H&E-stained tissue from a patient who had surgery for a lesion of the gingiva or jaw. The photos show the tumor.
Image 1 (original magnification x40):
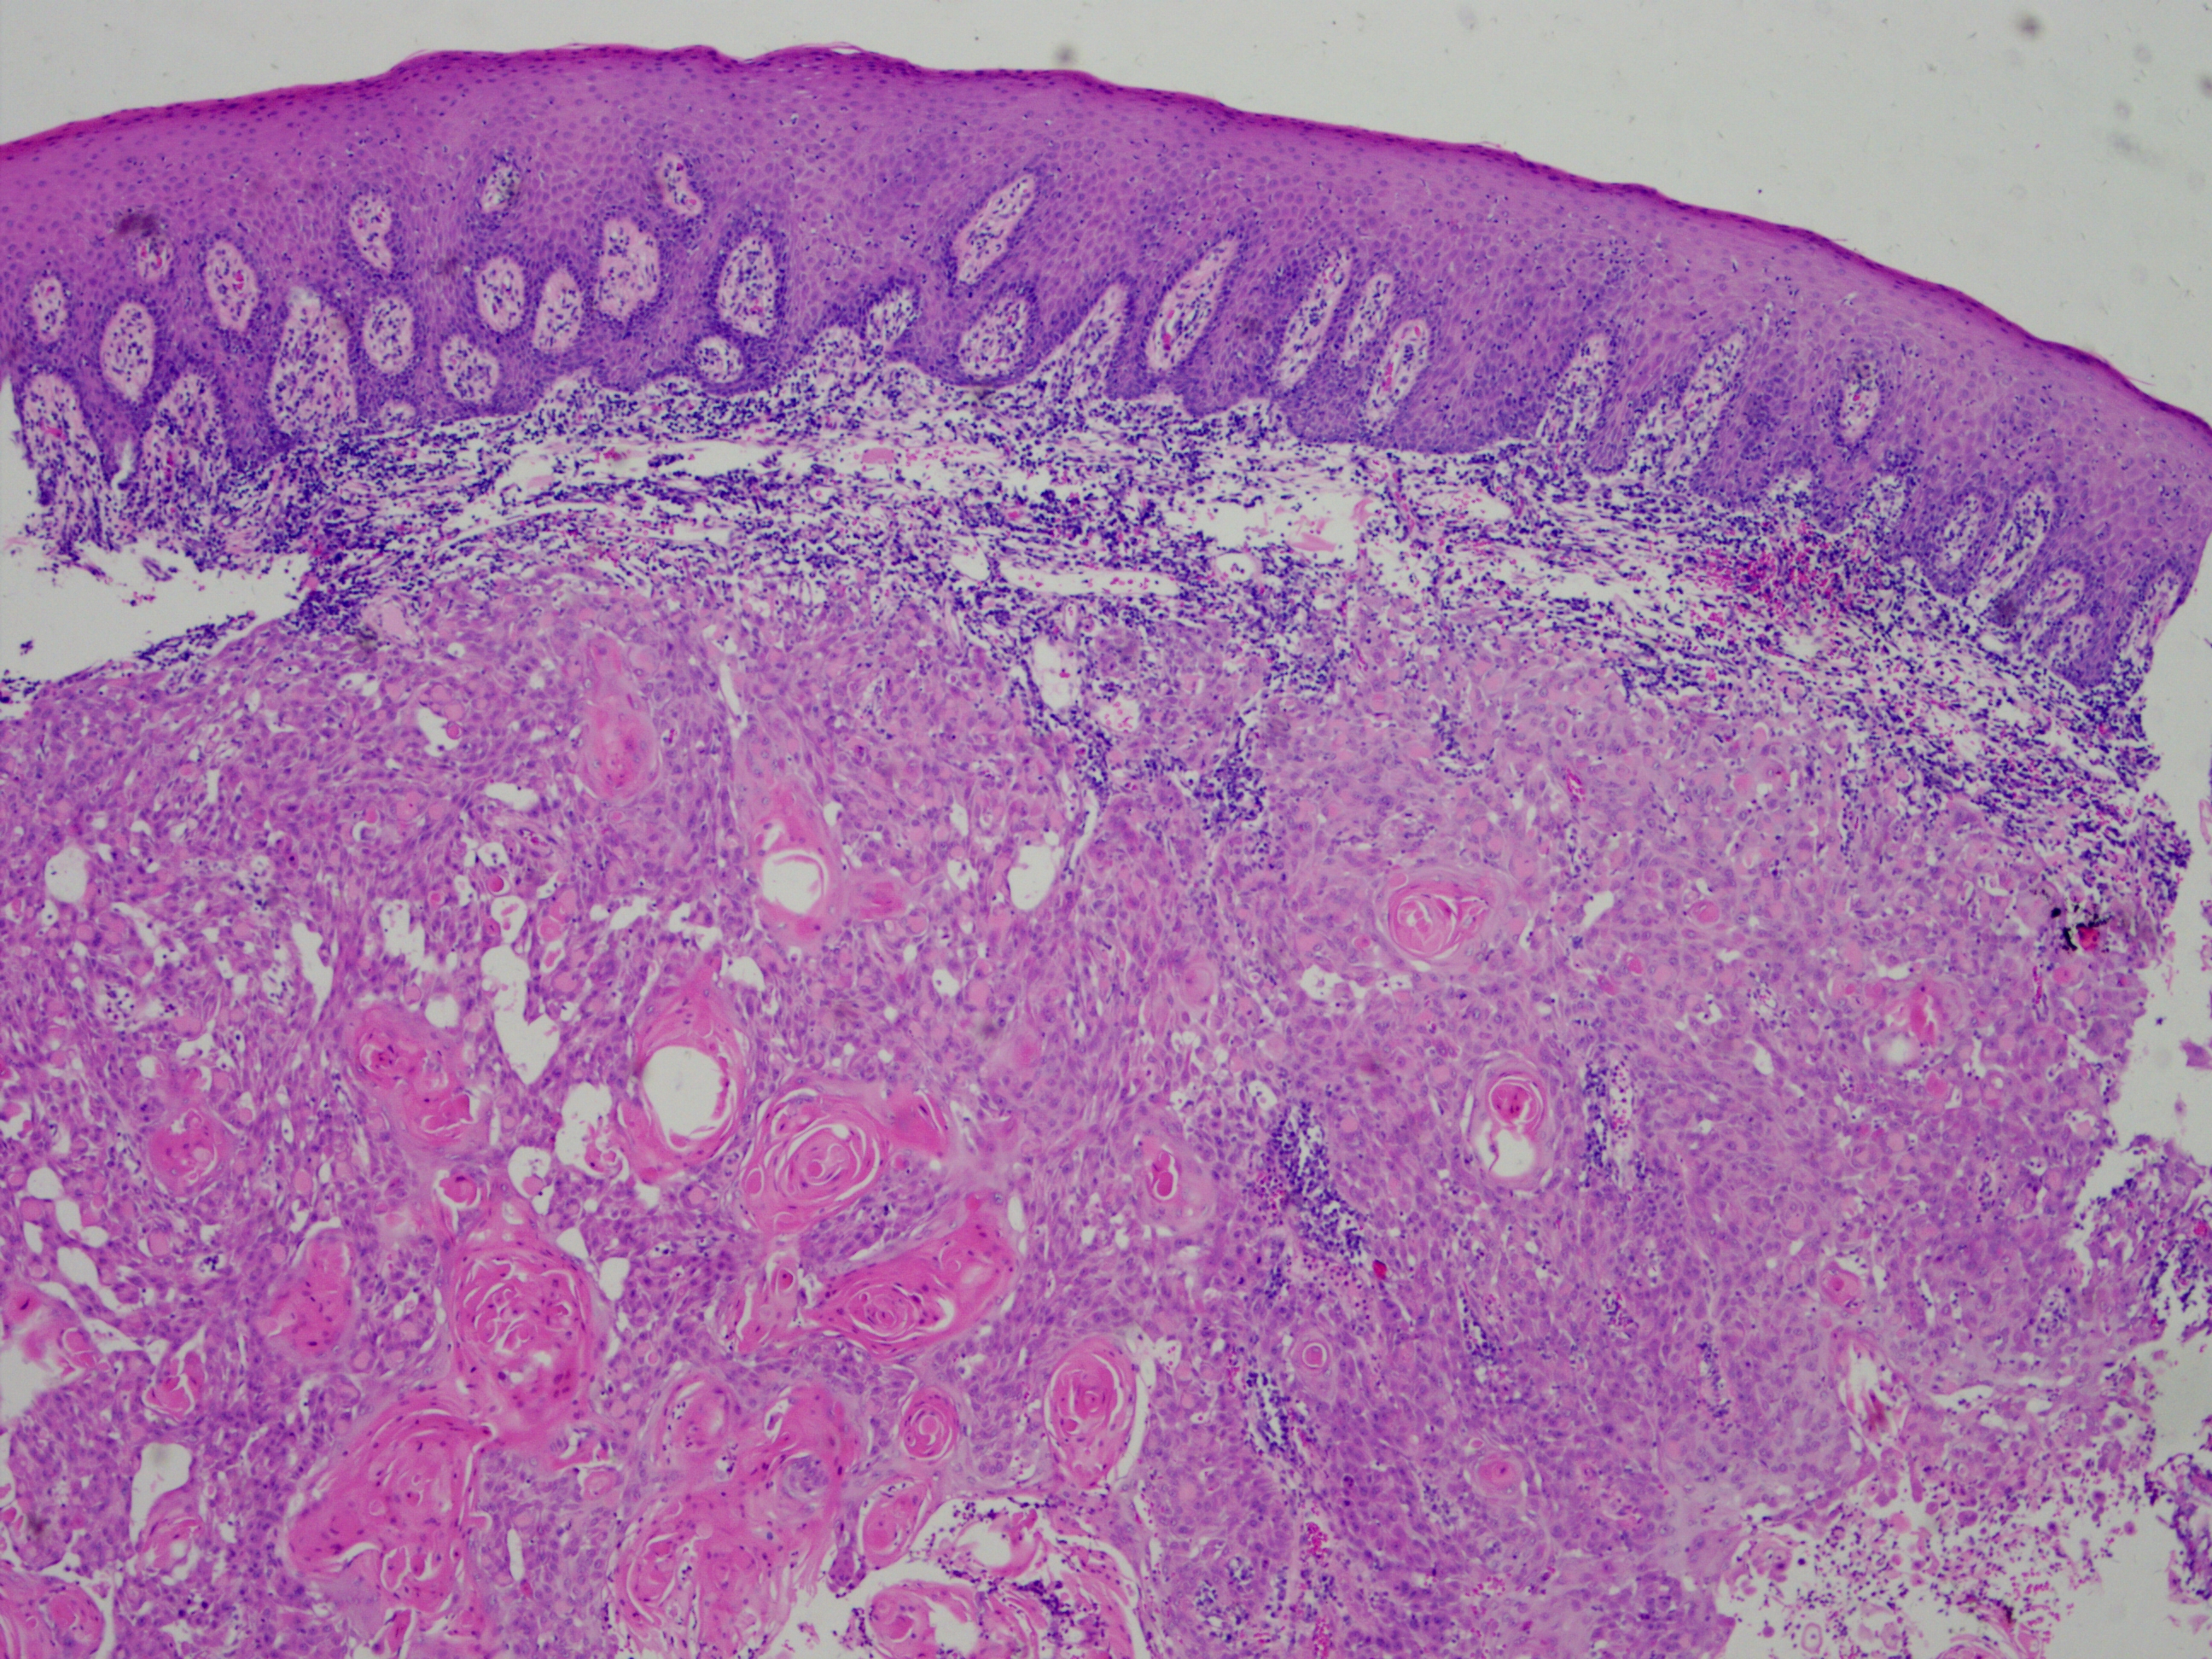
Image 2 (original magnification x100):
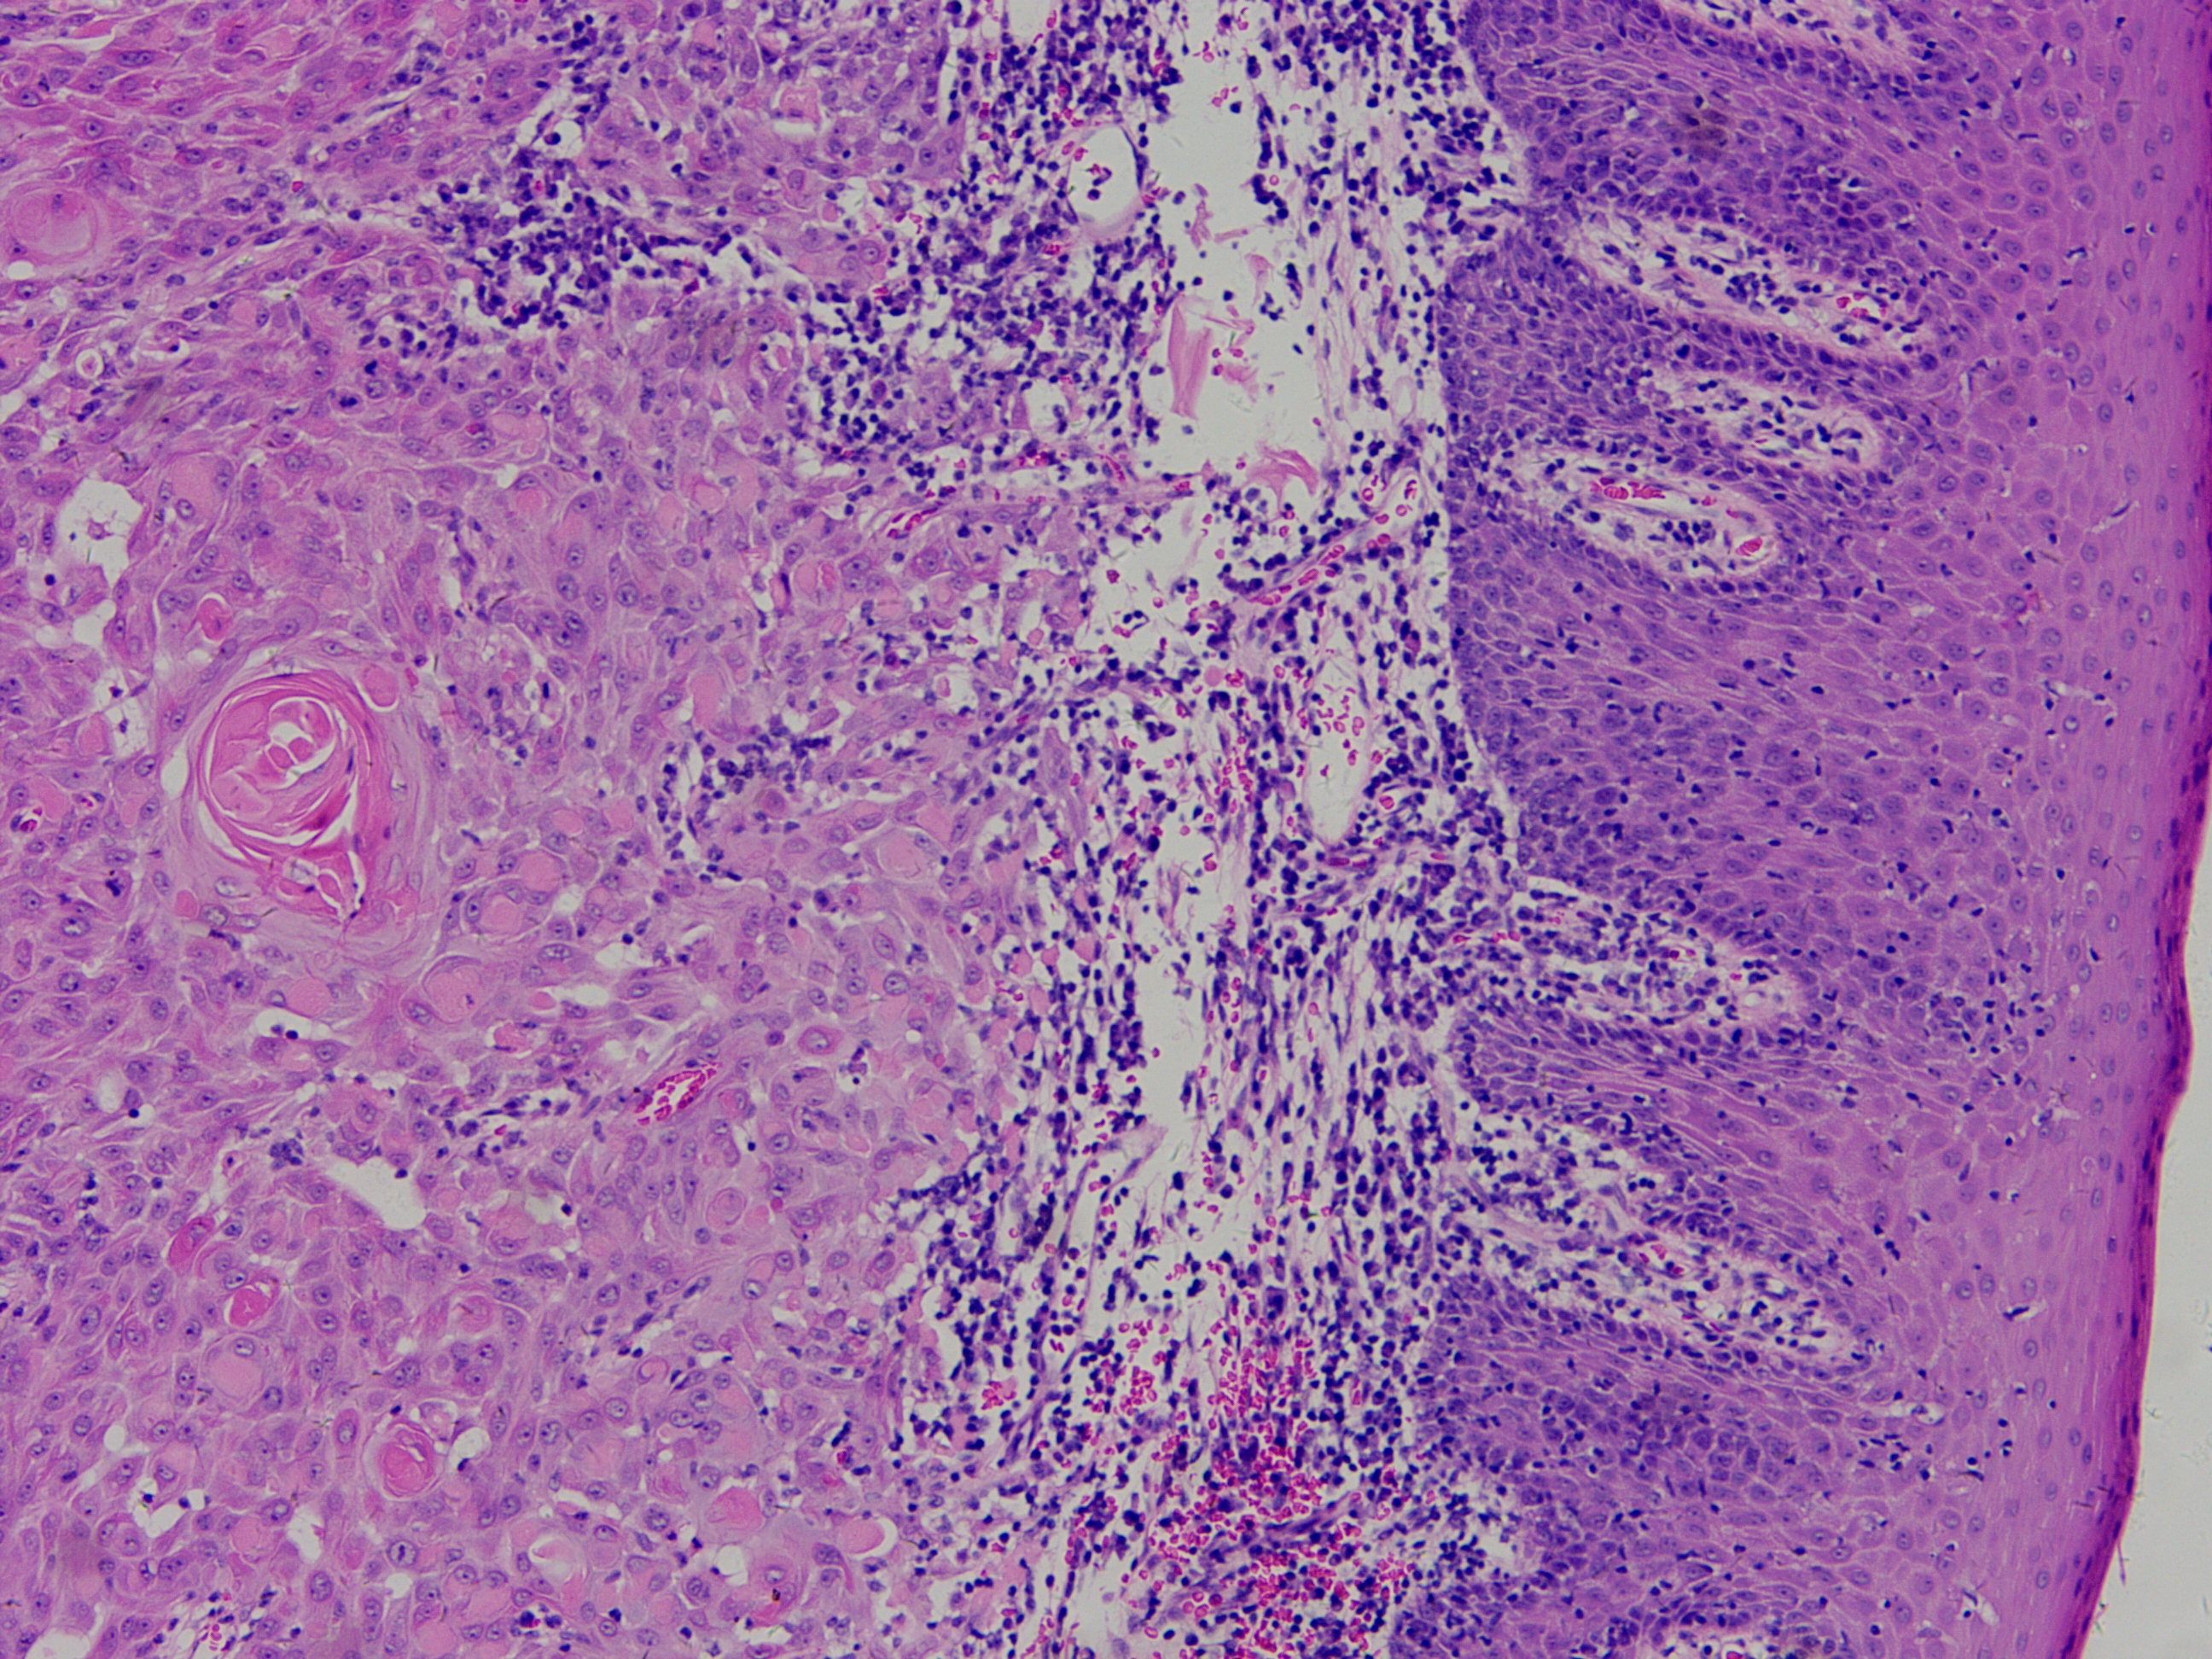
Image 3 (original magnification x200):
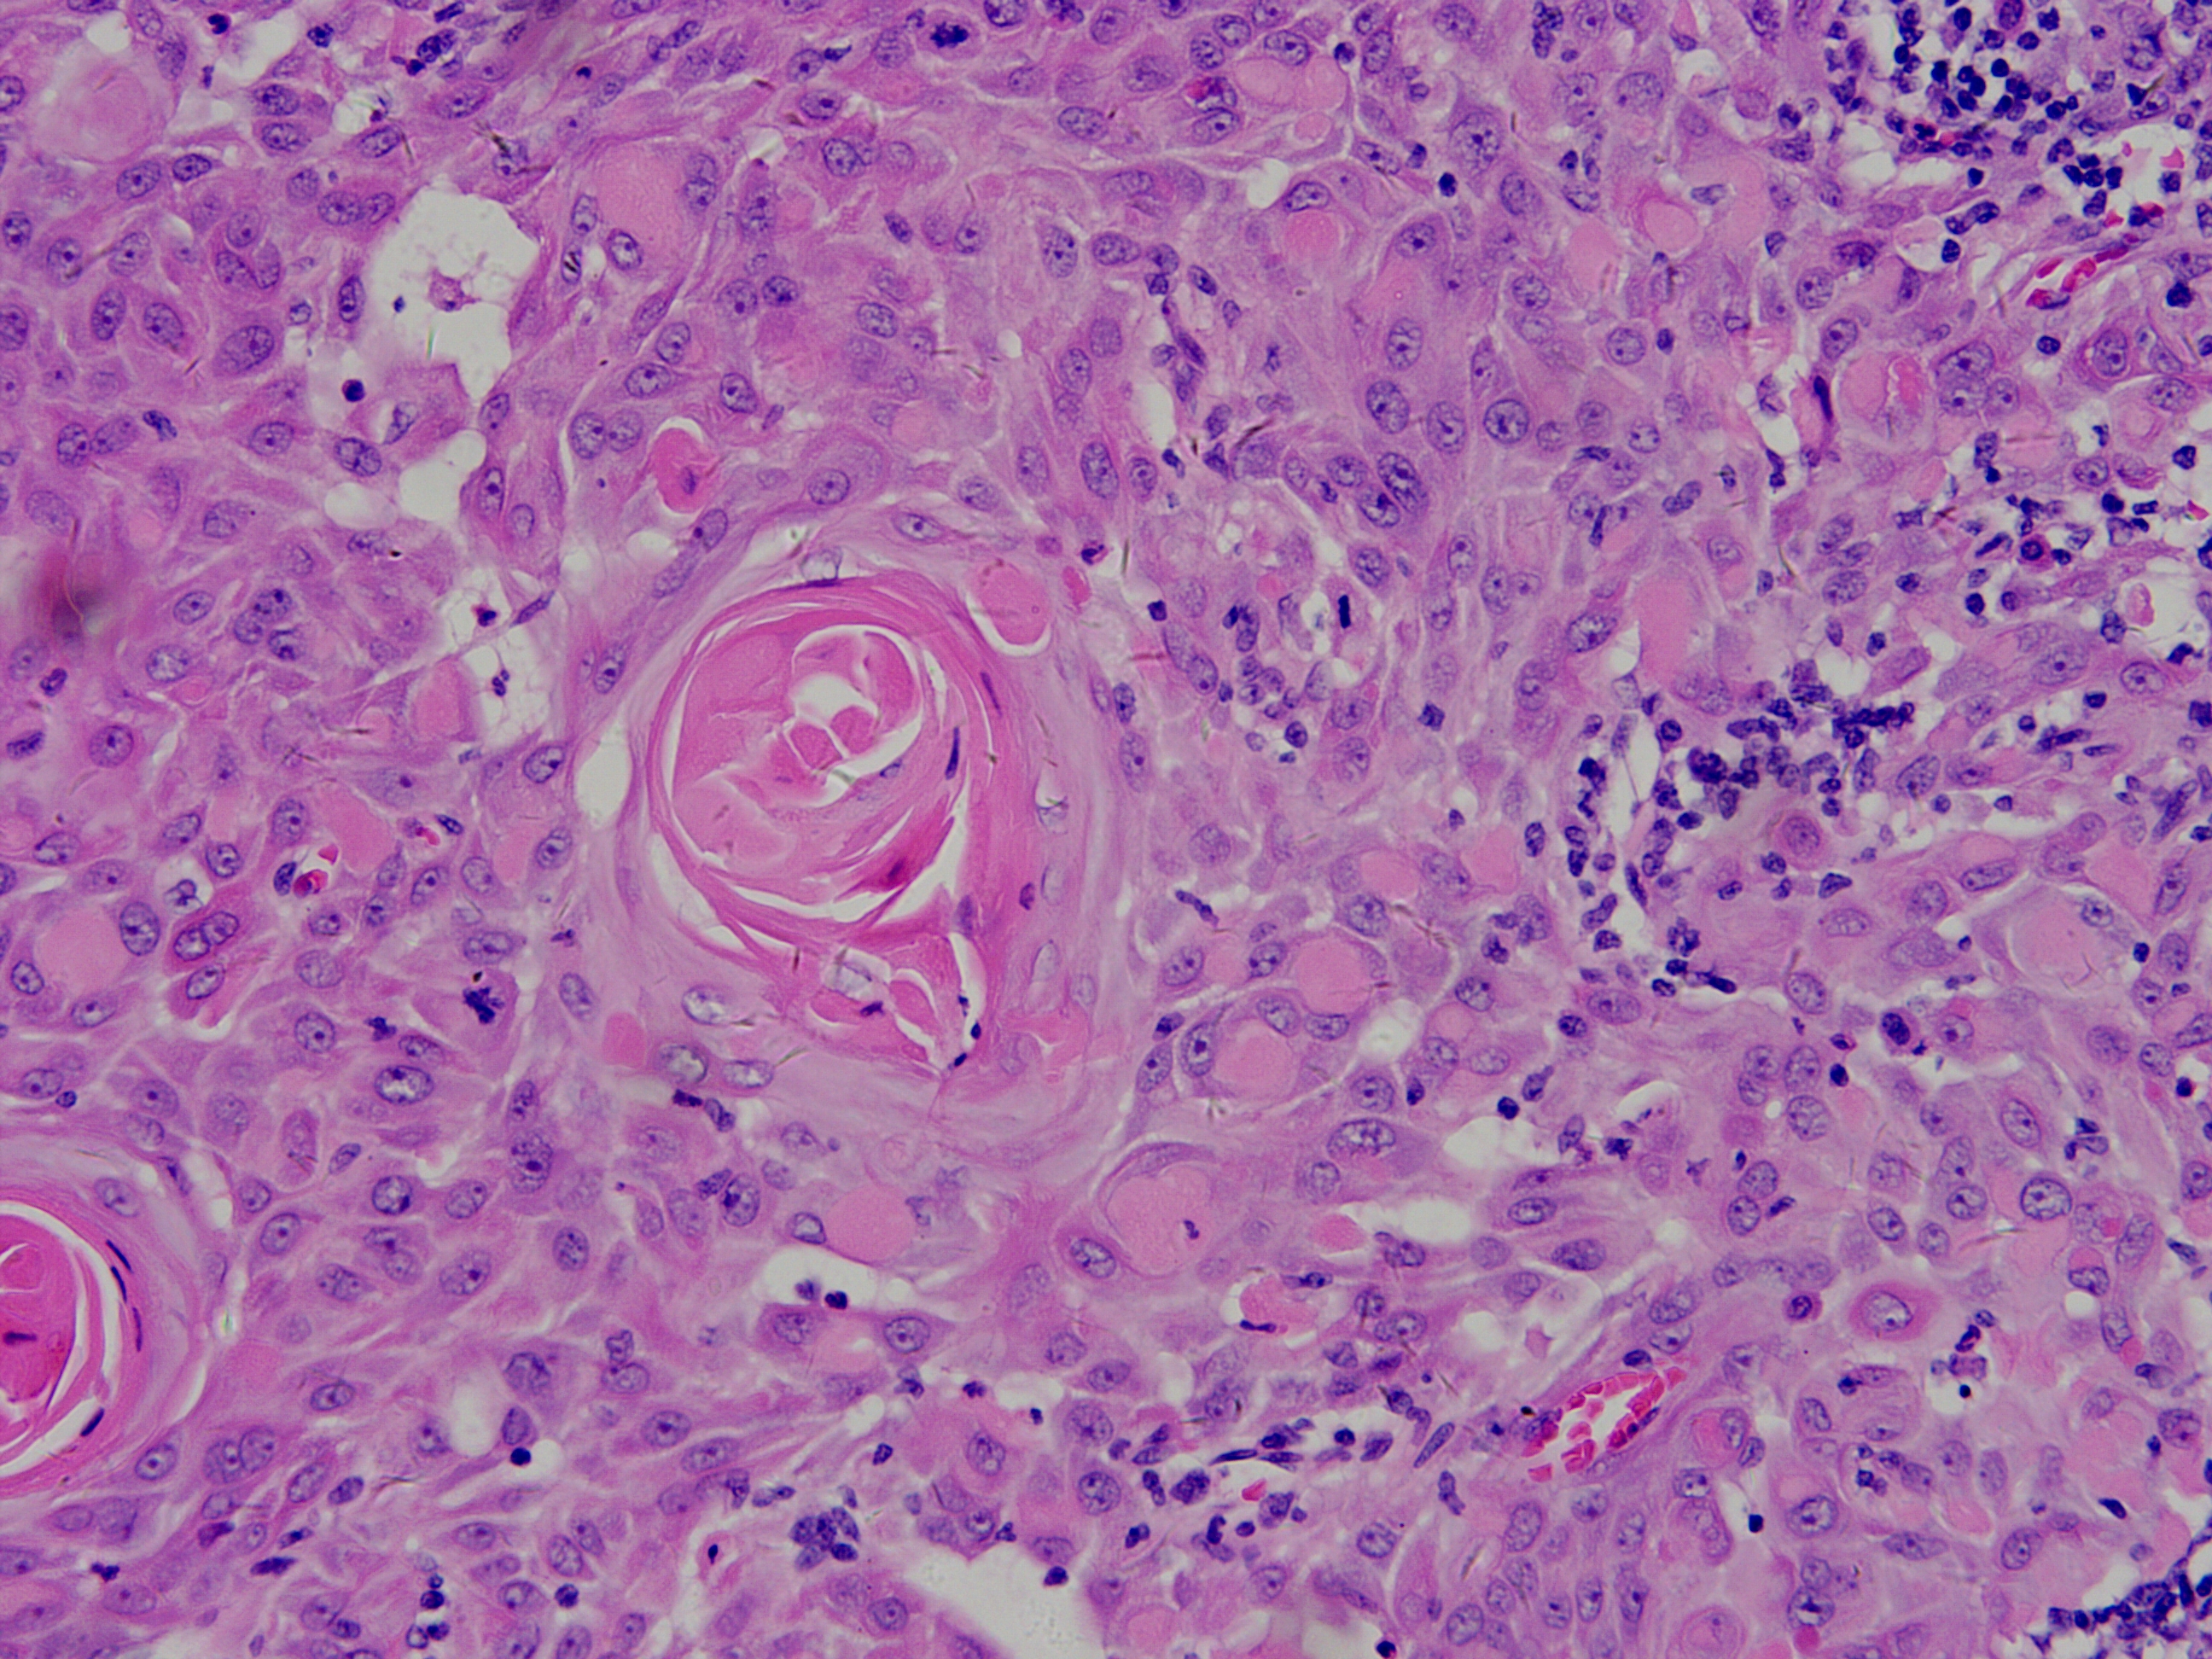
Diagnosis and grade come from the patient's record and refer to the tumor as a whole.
{"diagnosis": "squamous cell carcinoma", "differentiation": "moderately differentiated"}